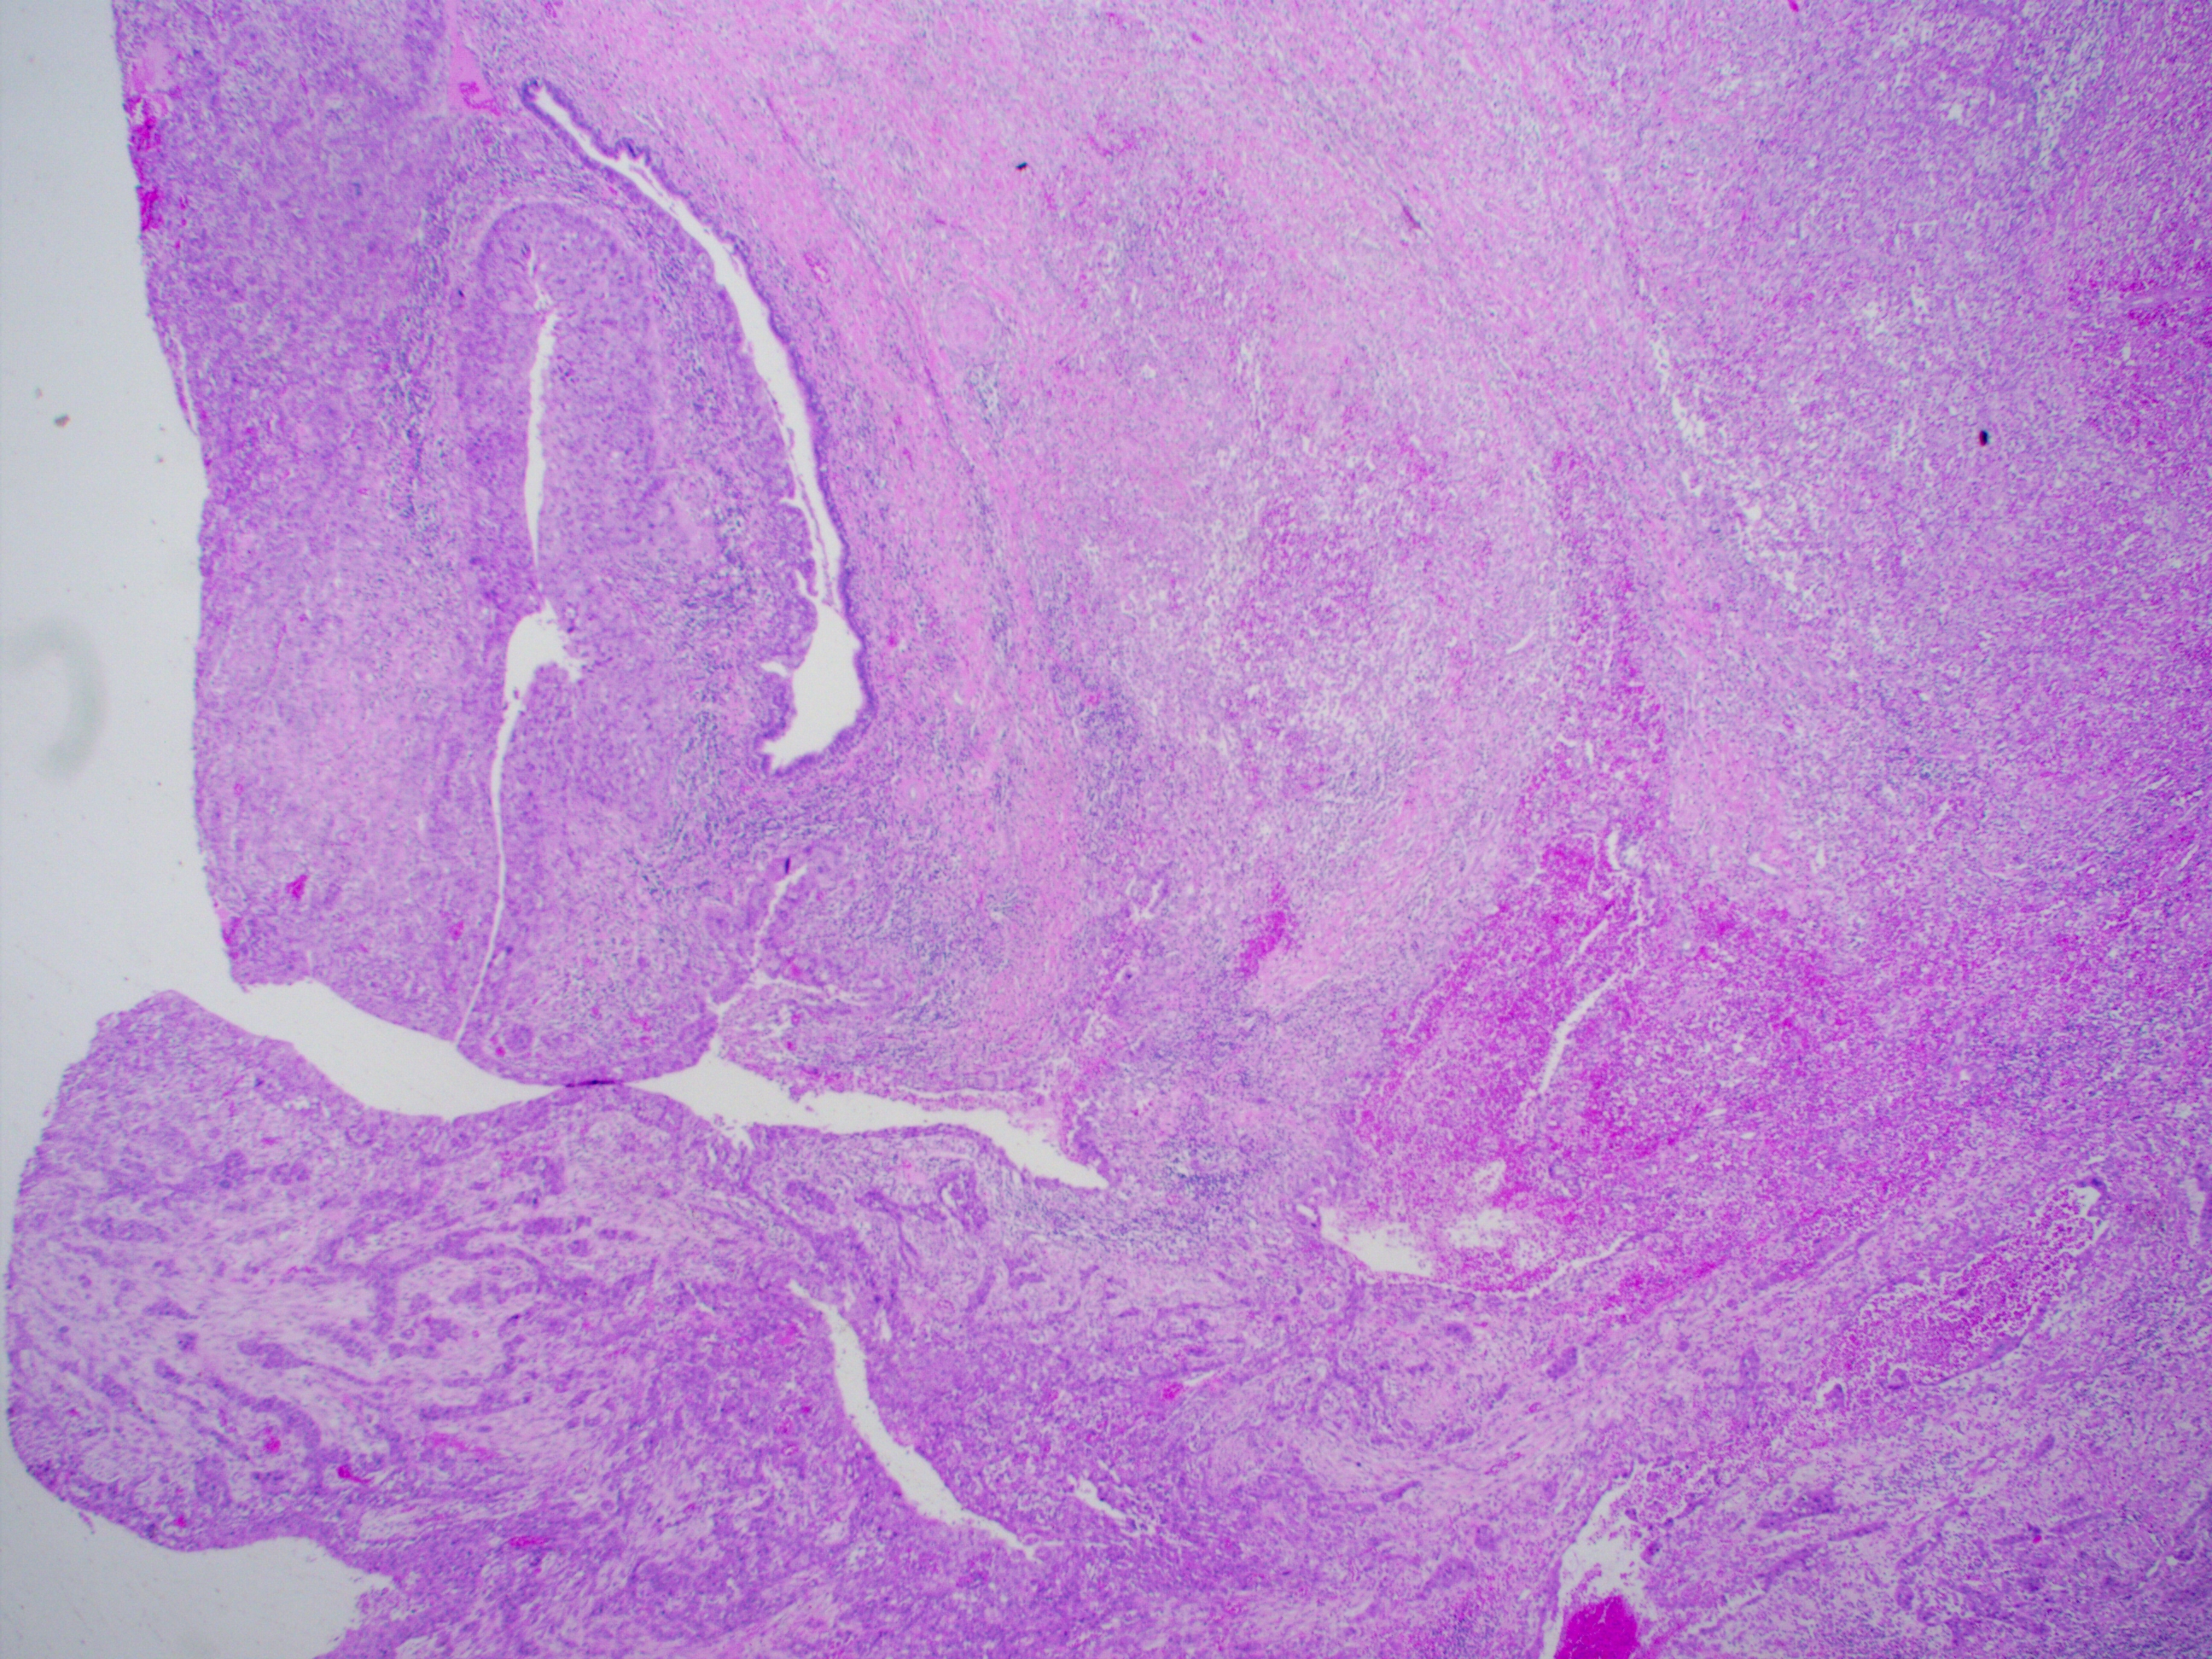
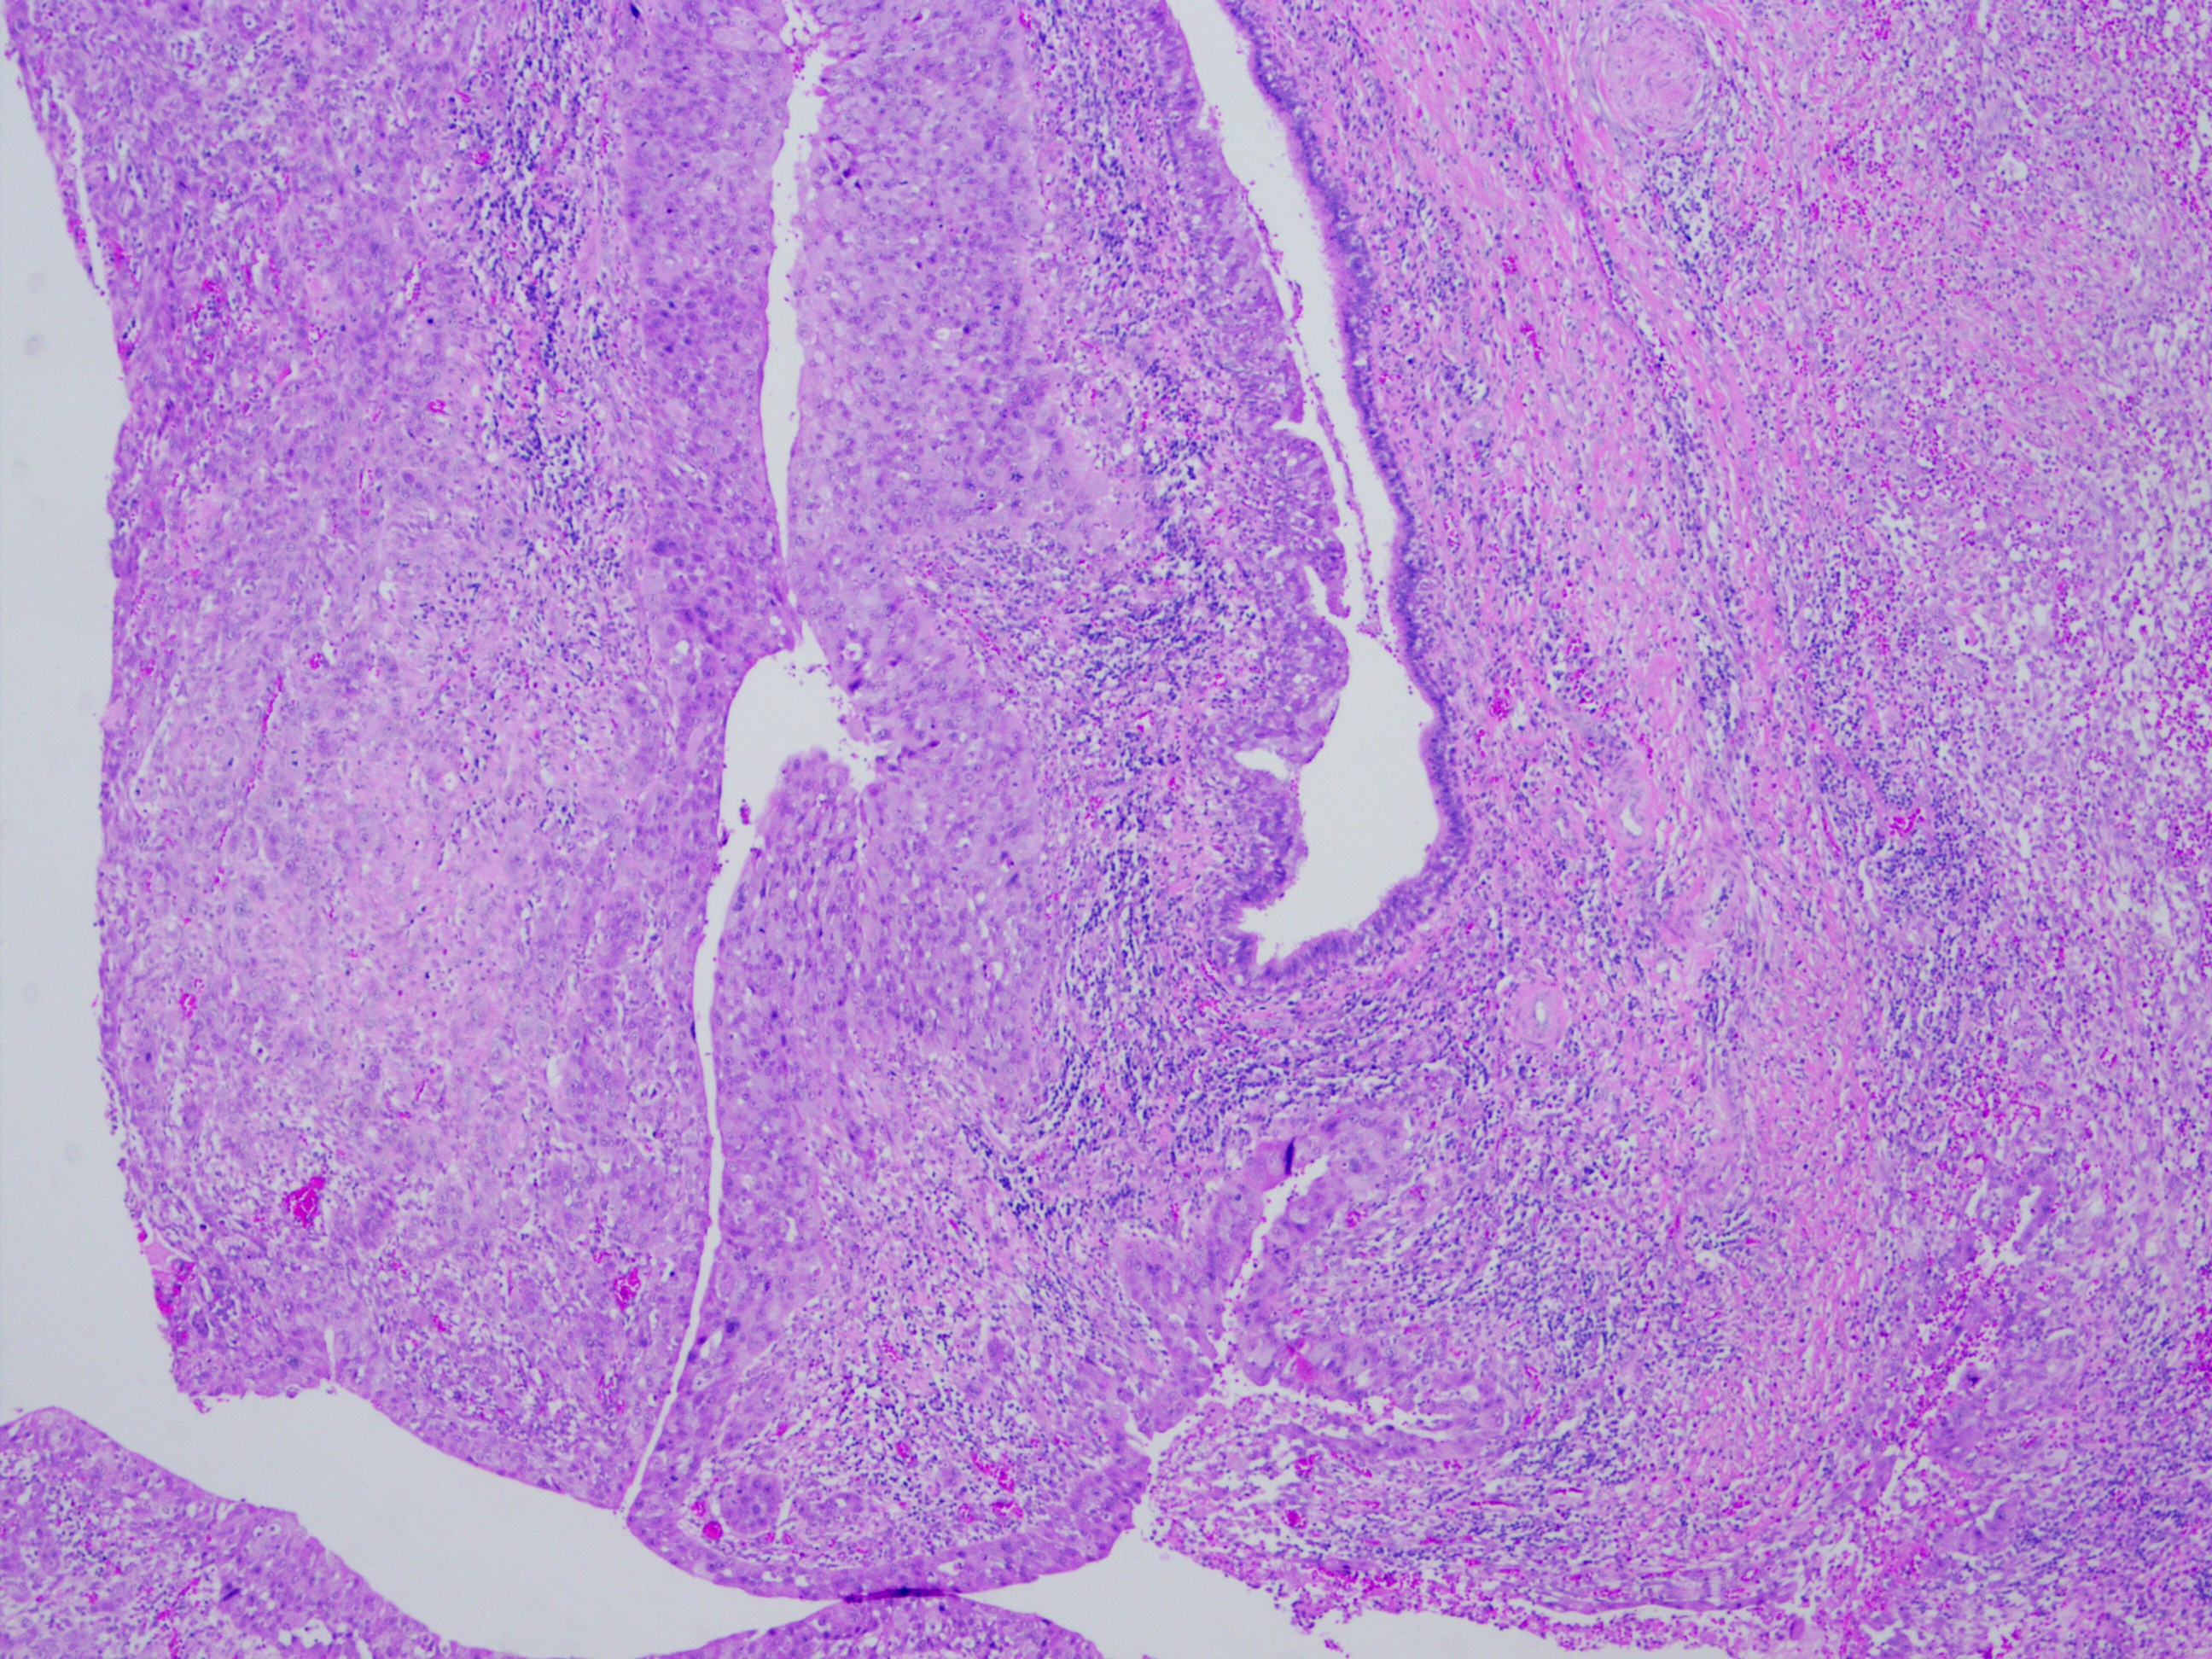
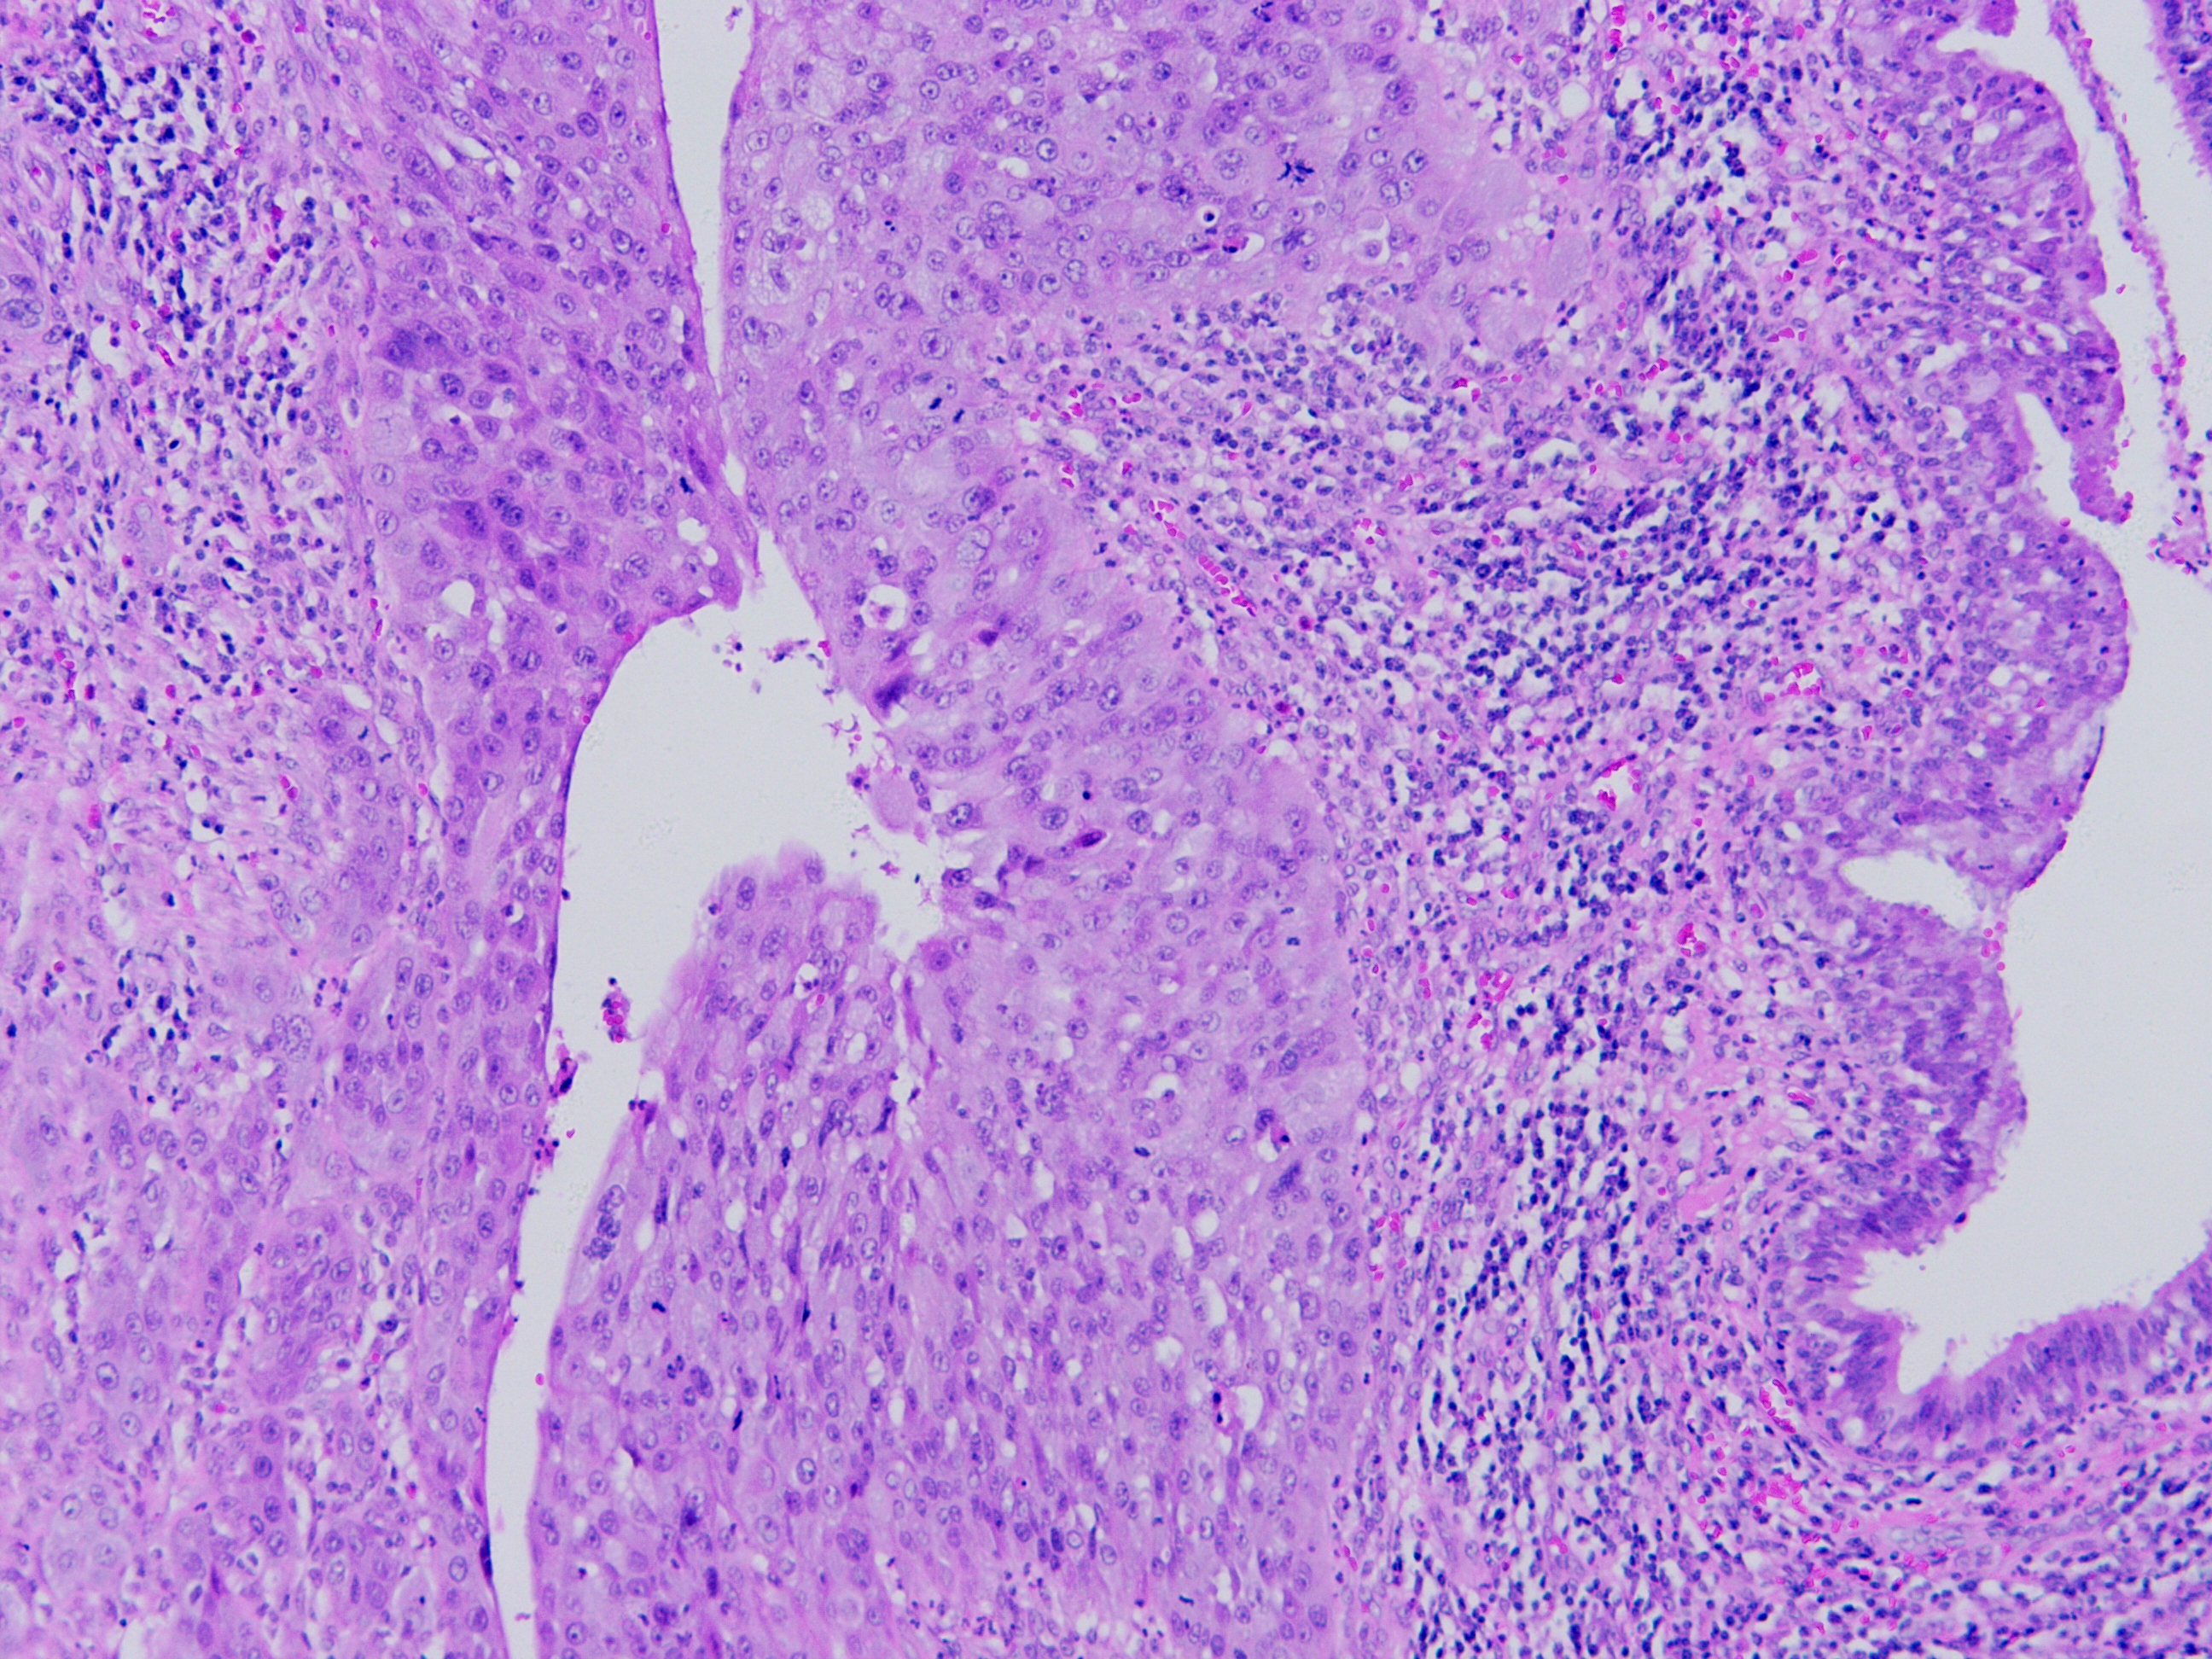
H&E section from the tongue showing the central part of the tumor at original magnifications of x20, x40 and x100, in that order.
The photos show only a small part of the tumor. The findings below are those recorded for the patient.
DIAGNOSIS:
Squamous cell carcinoma (SCC), poorly differentiated.
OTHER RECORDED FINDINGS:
Recorded findings include perineural invasion (PNI). There is no record of intravascular tumor emboli or metastasis to head and neck lymph nodes. The record gives the resection margin as clear of tumor.